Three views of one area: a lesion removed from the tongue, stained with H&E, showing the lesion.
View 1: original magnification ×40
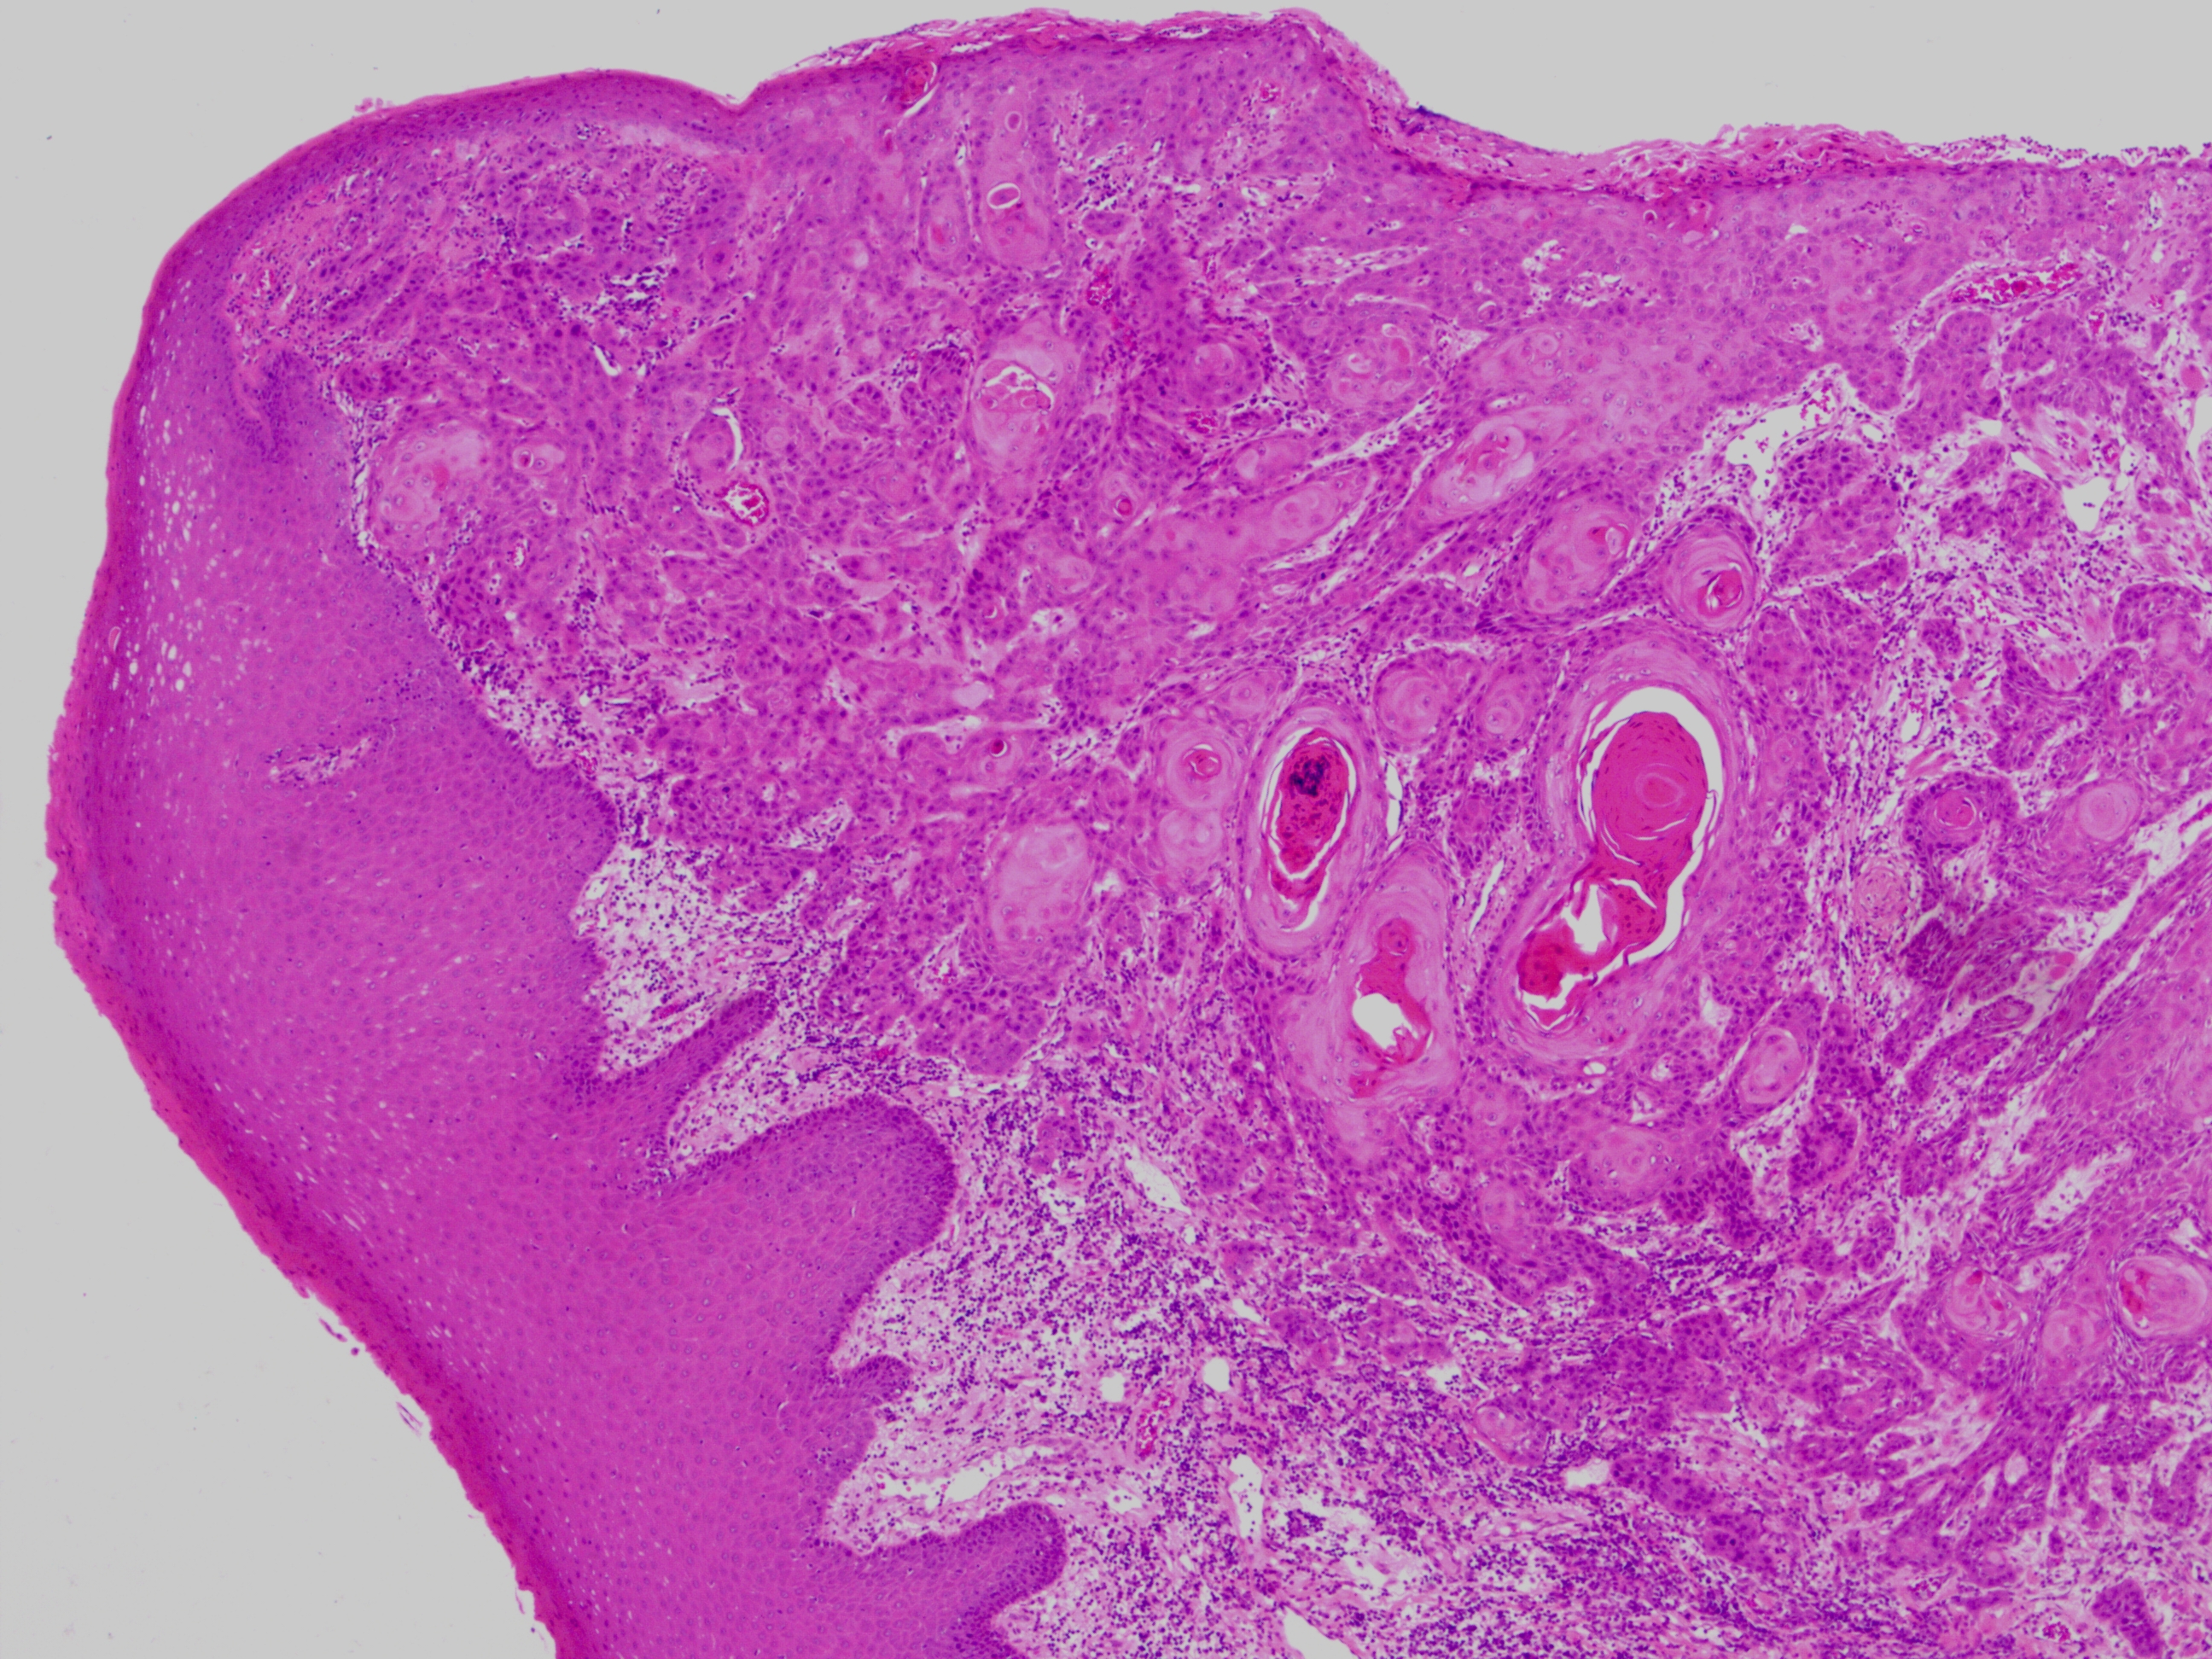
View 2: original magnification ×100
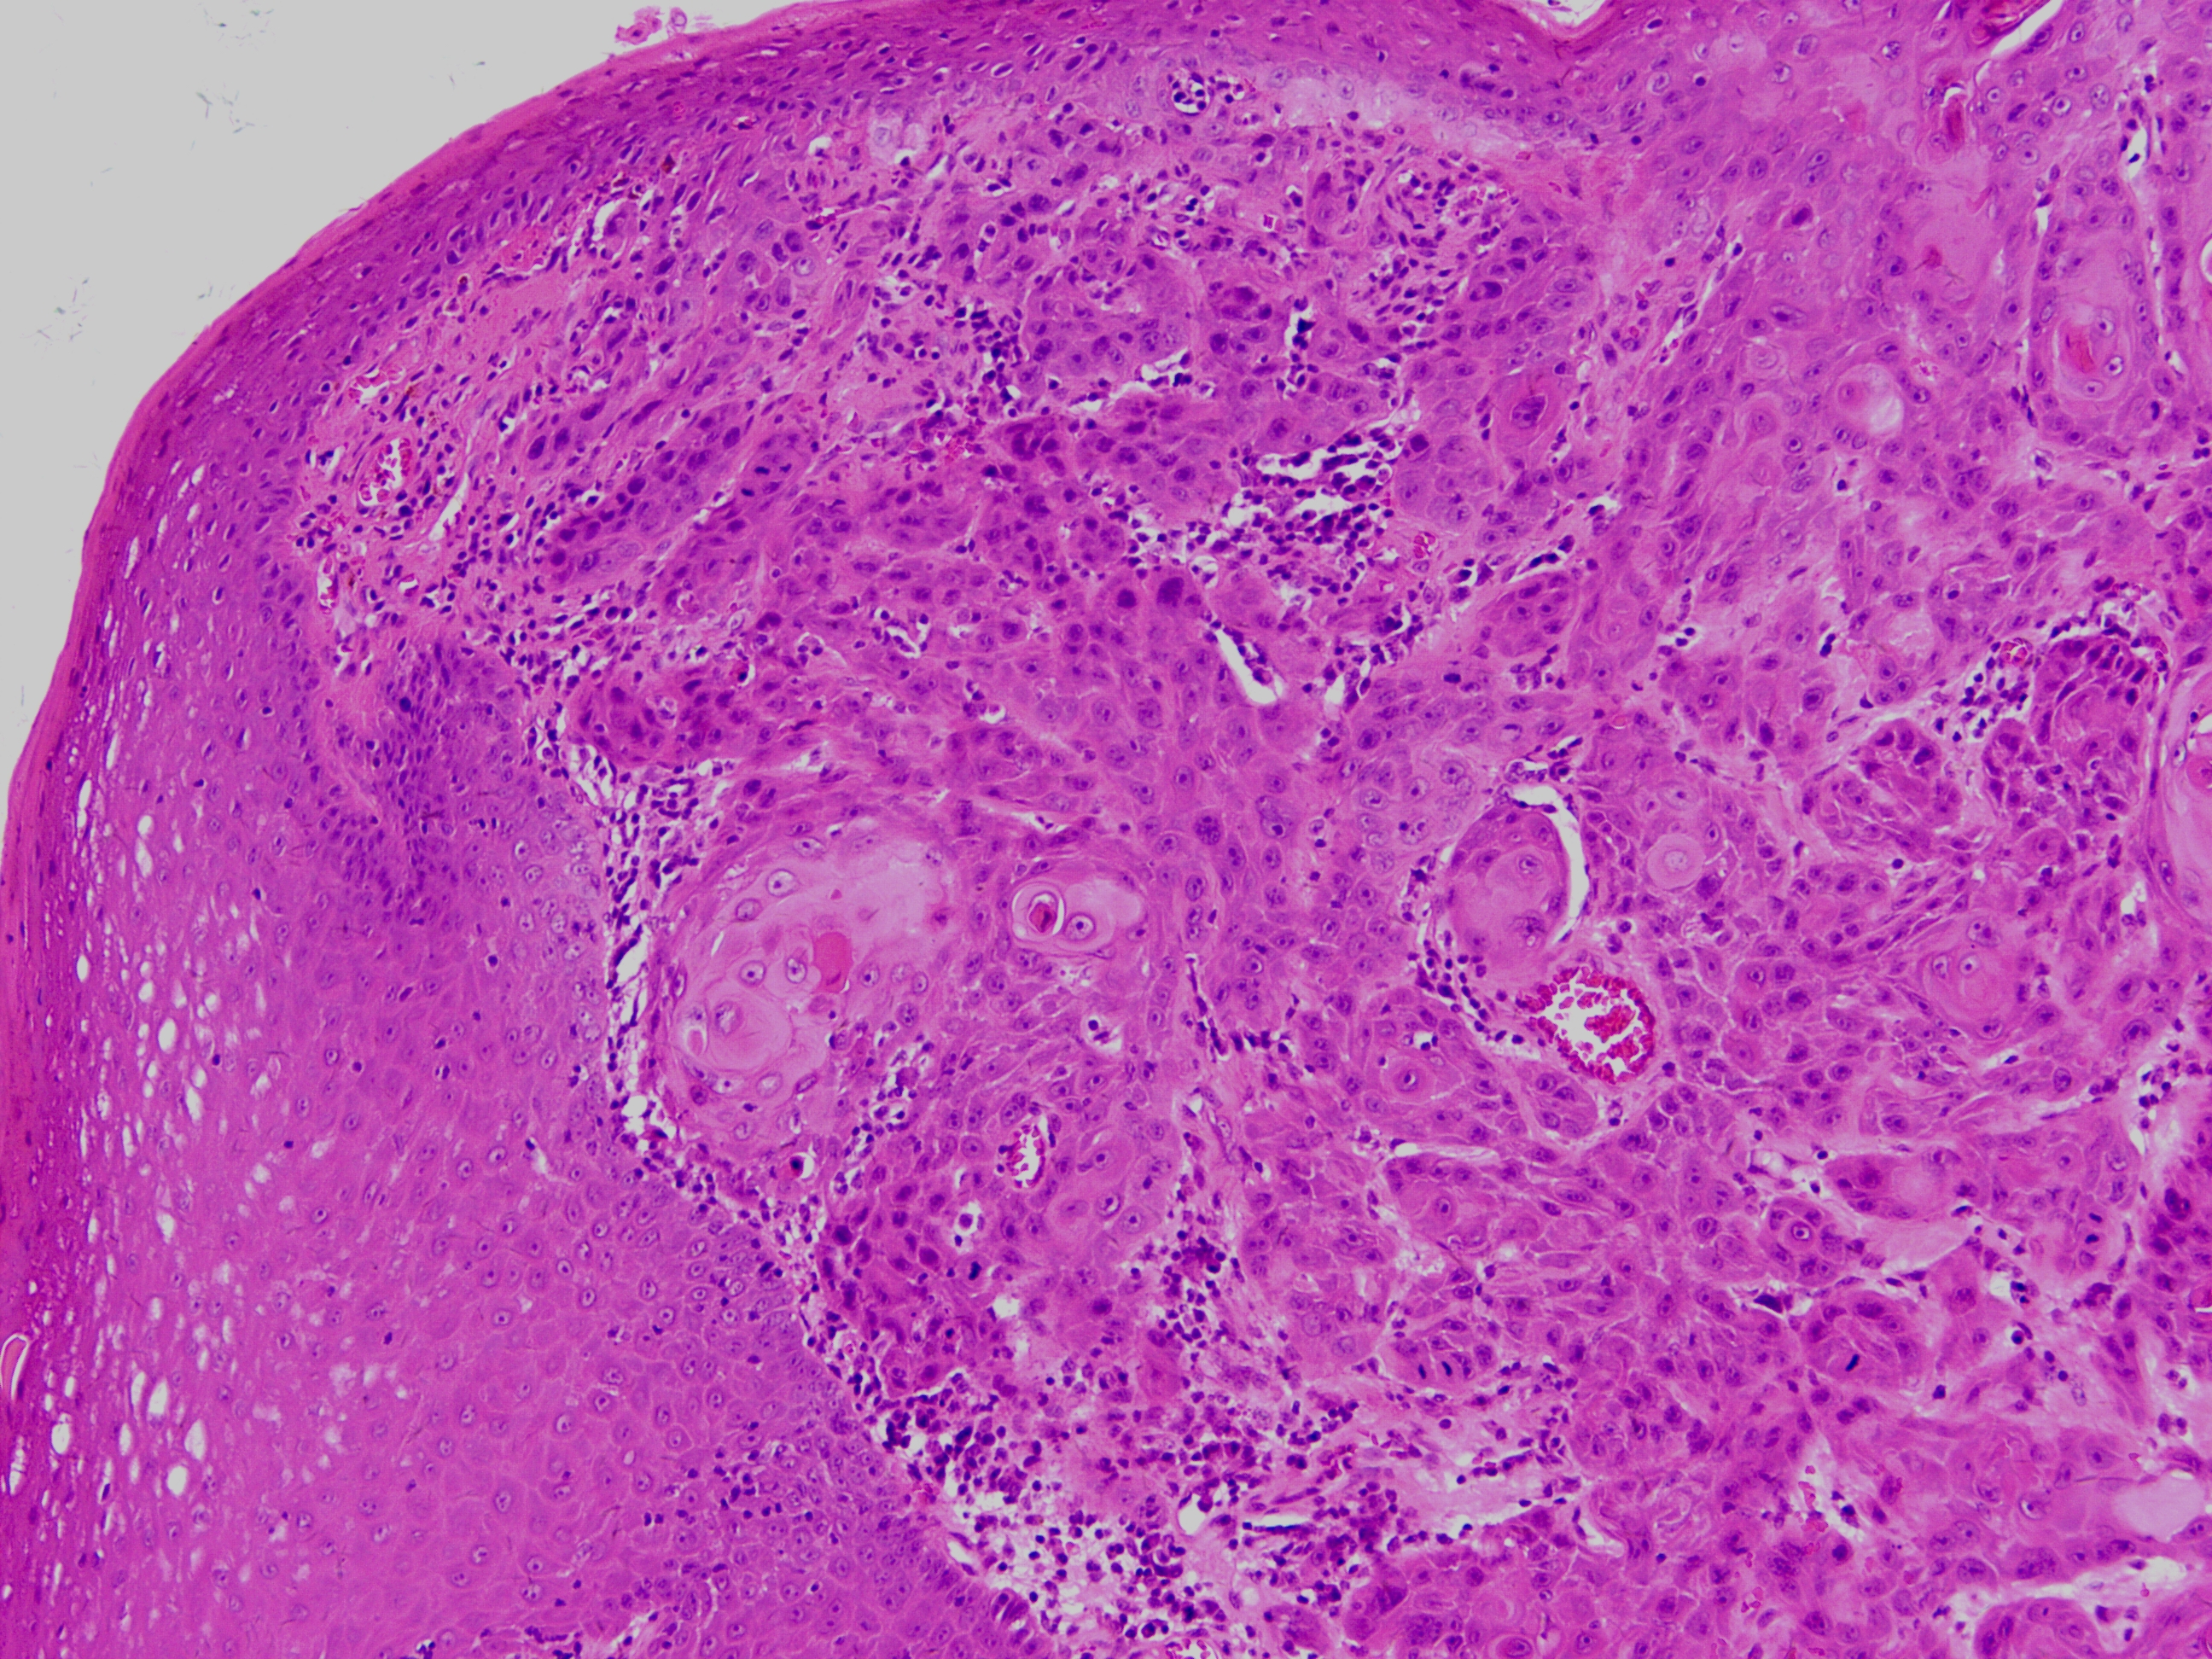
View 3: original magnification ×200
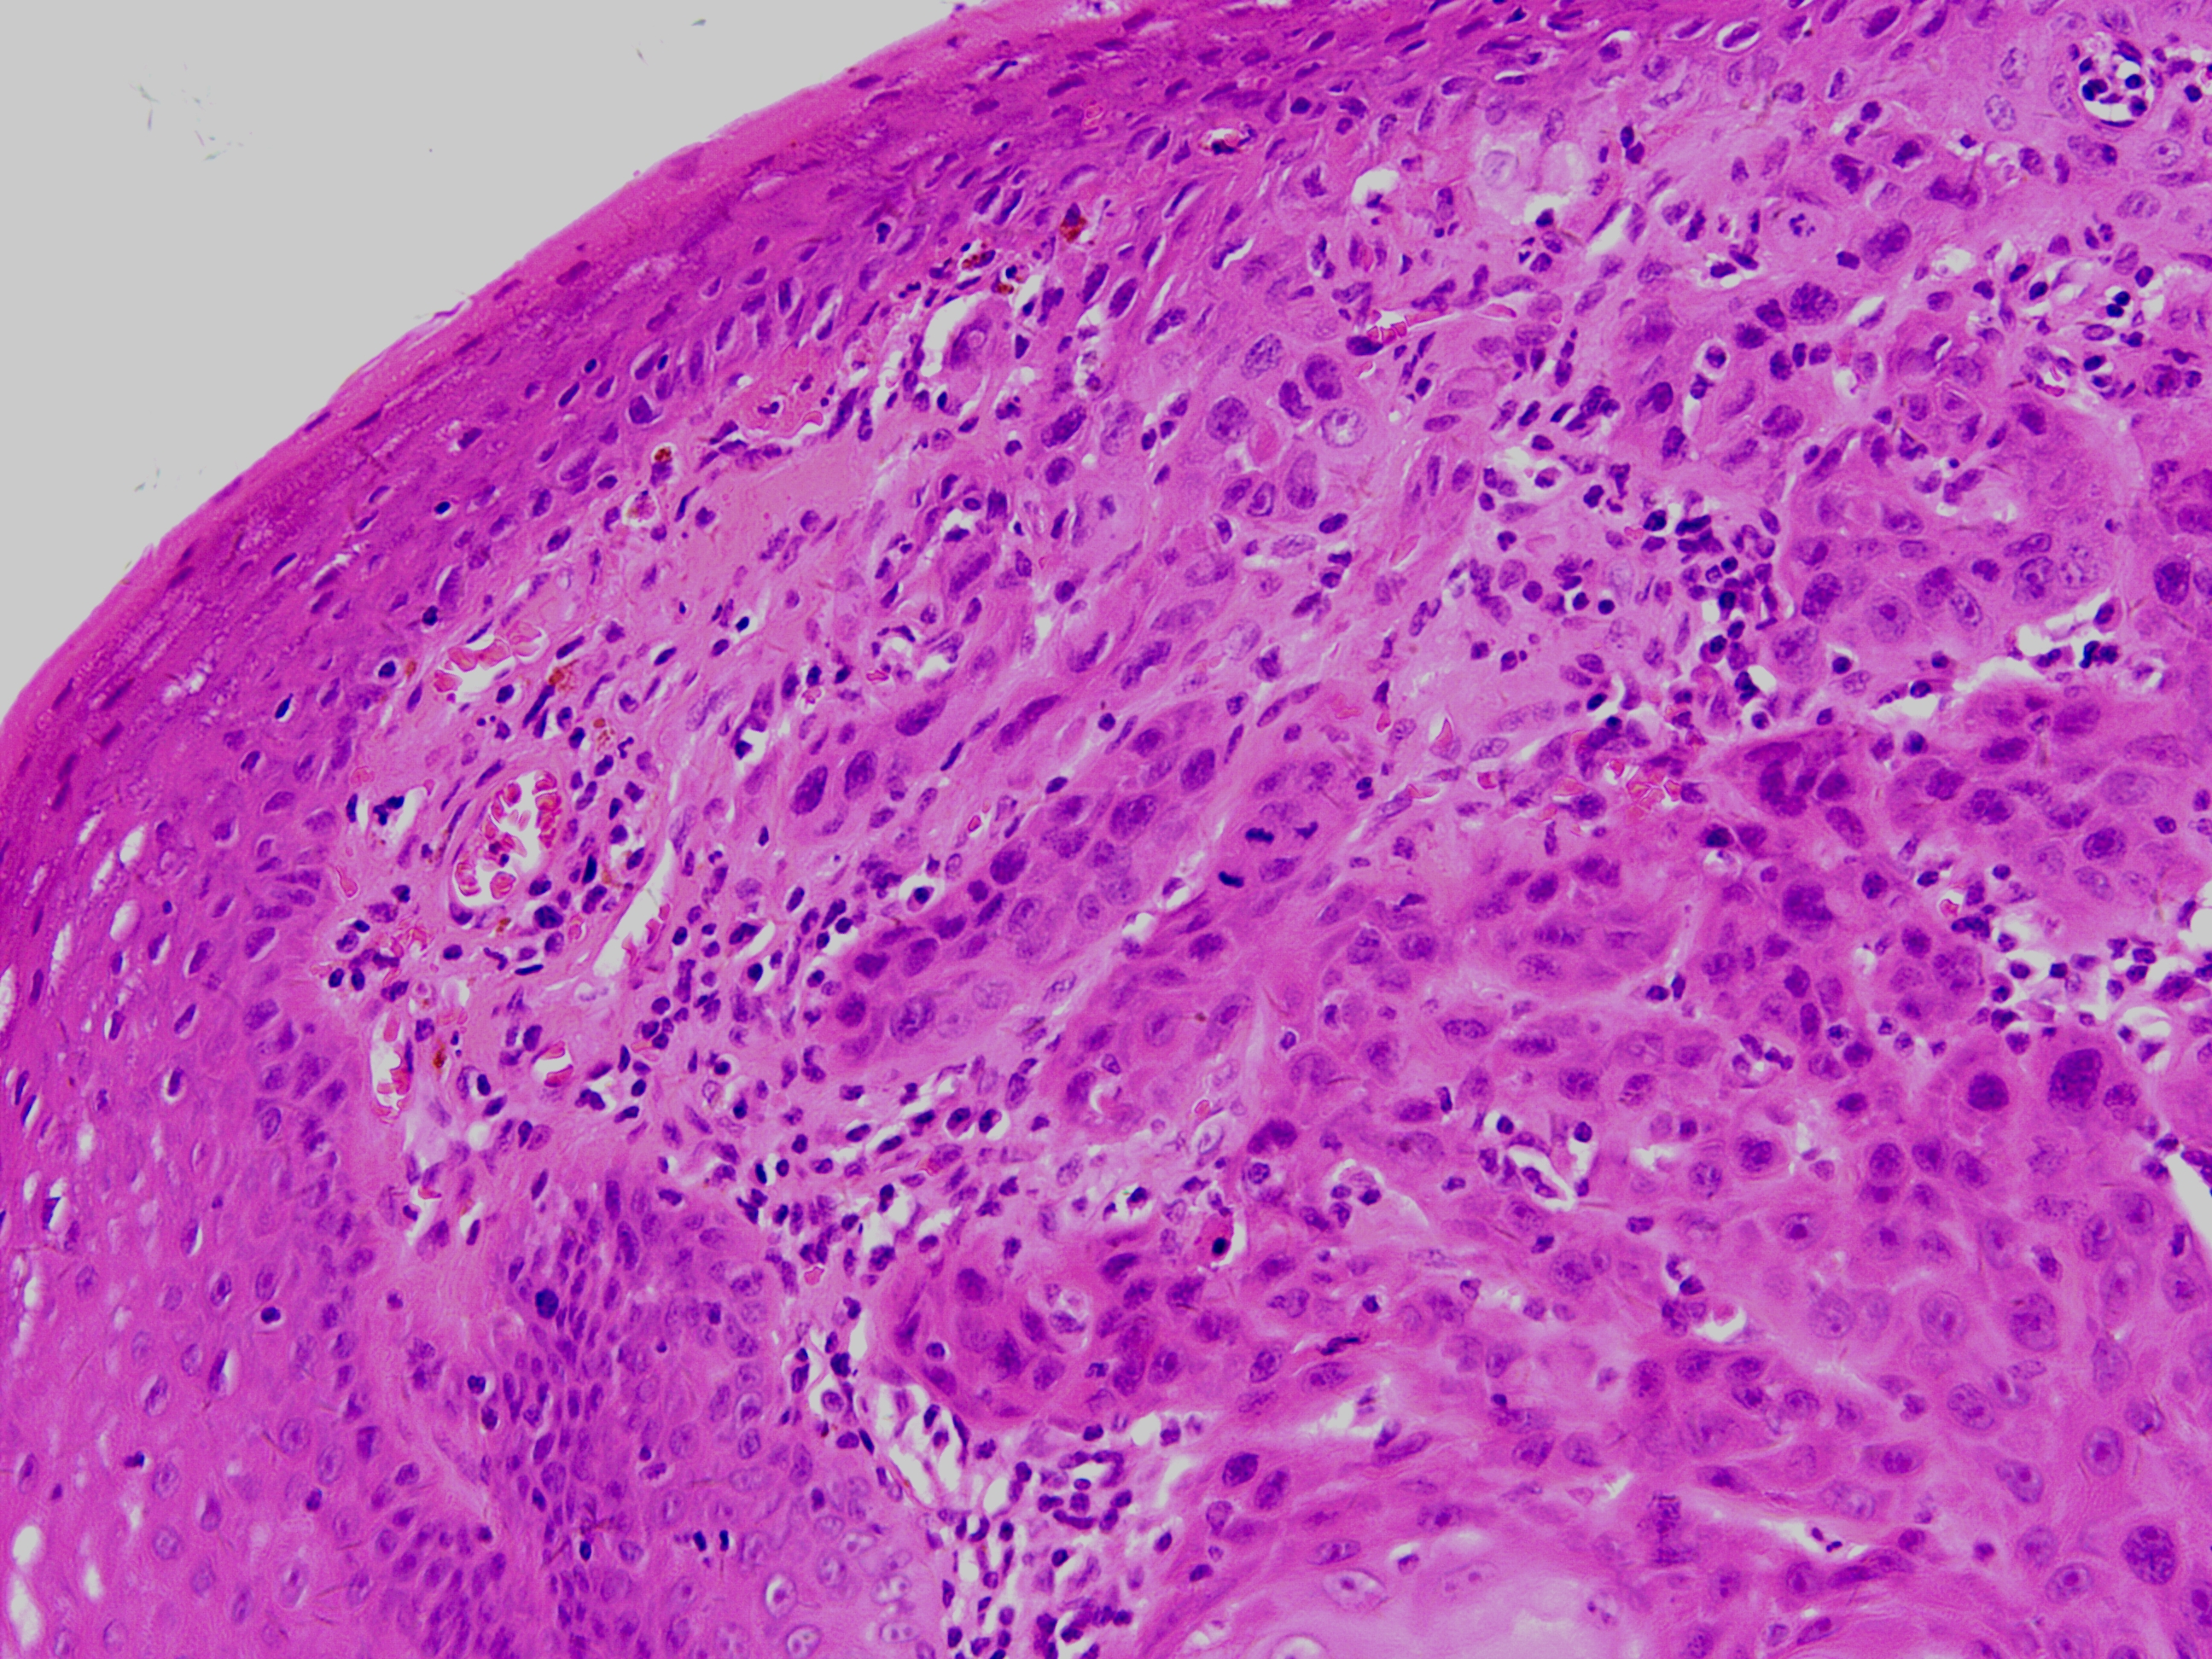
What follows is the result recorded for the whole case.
Pathology gave a diagnosis of moderately differentiated squamous cell carcinoma of the tongue.